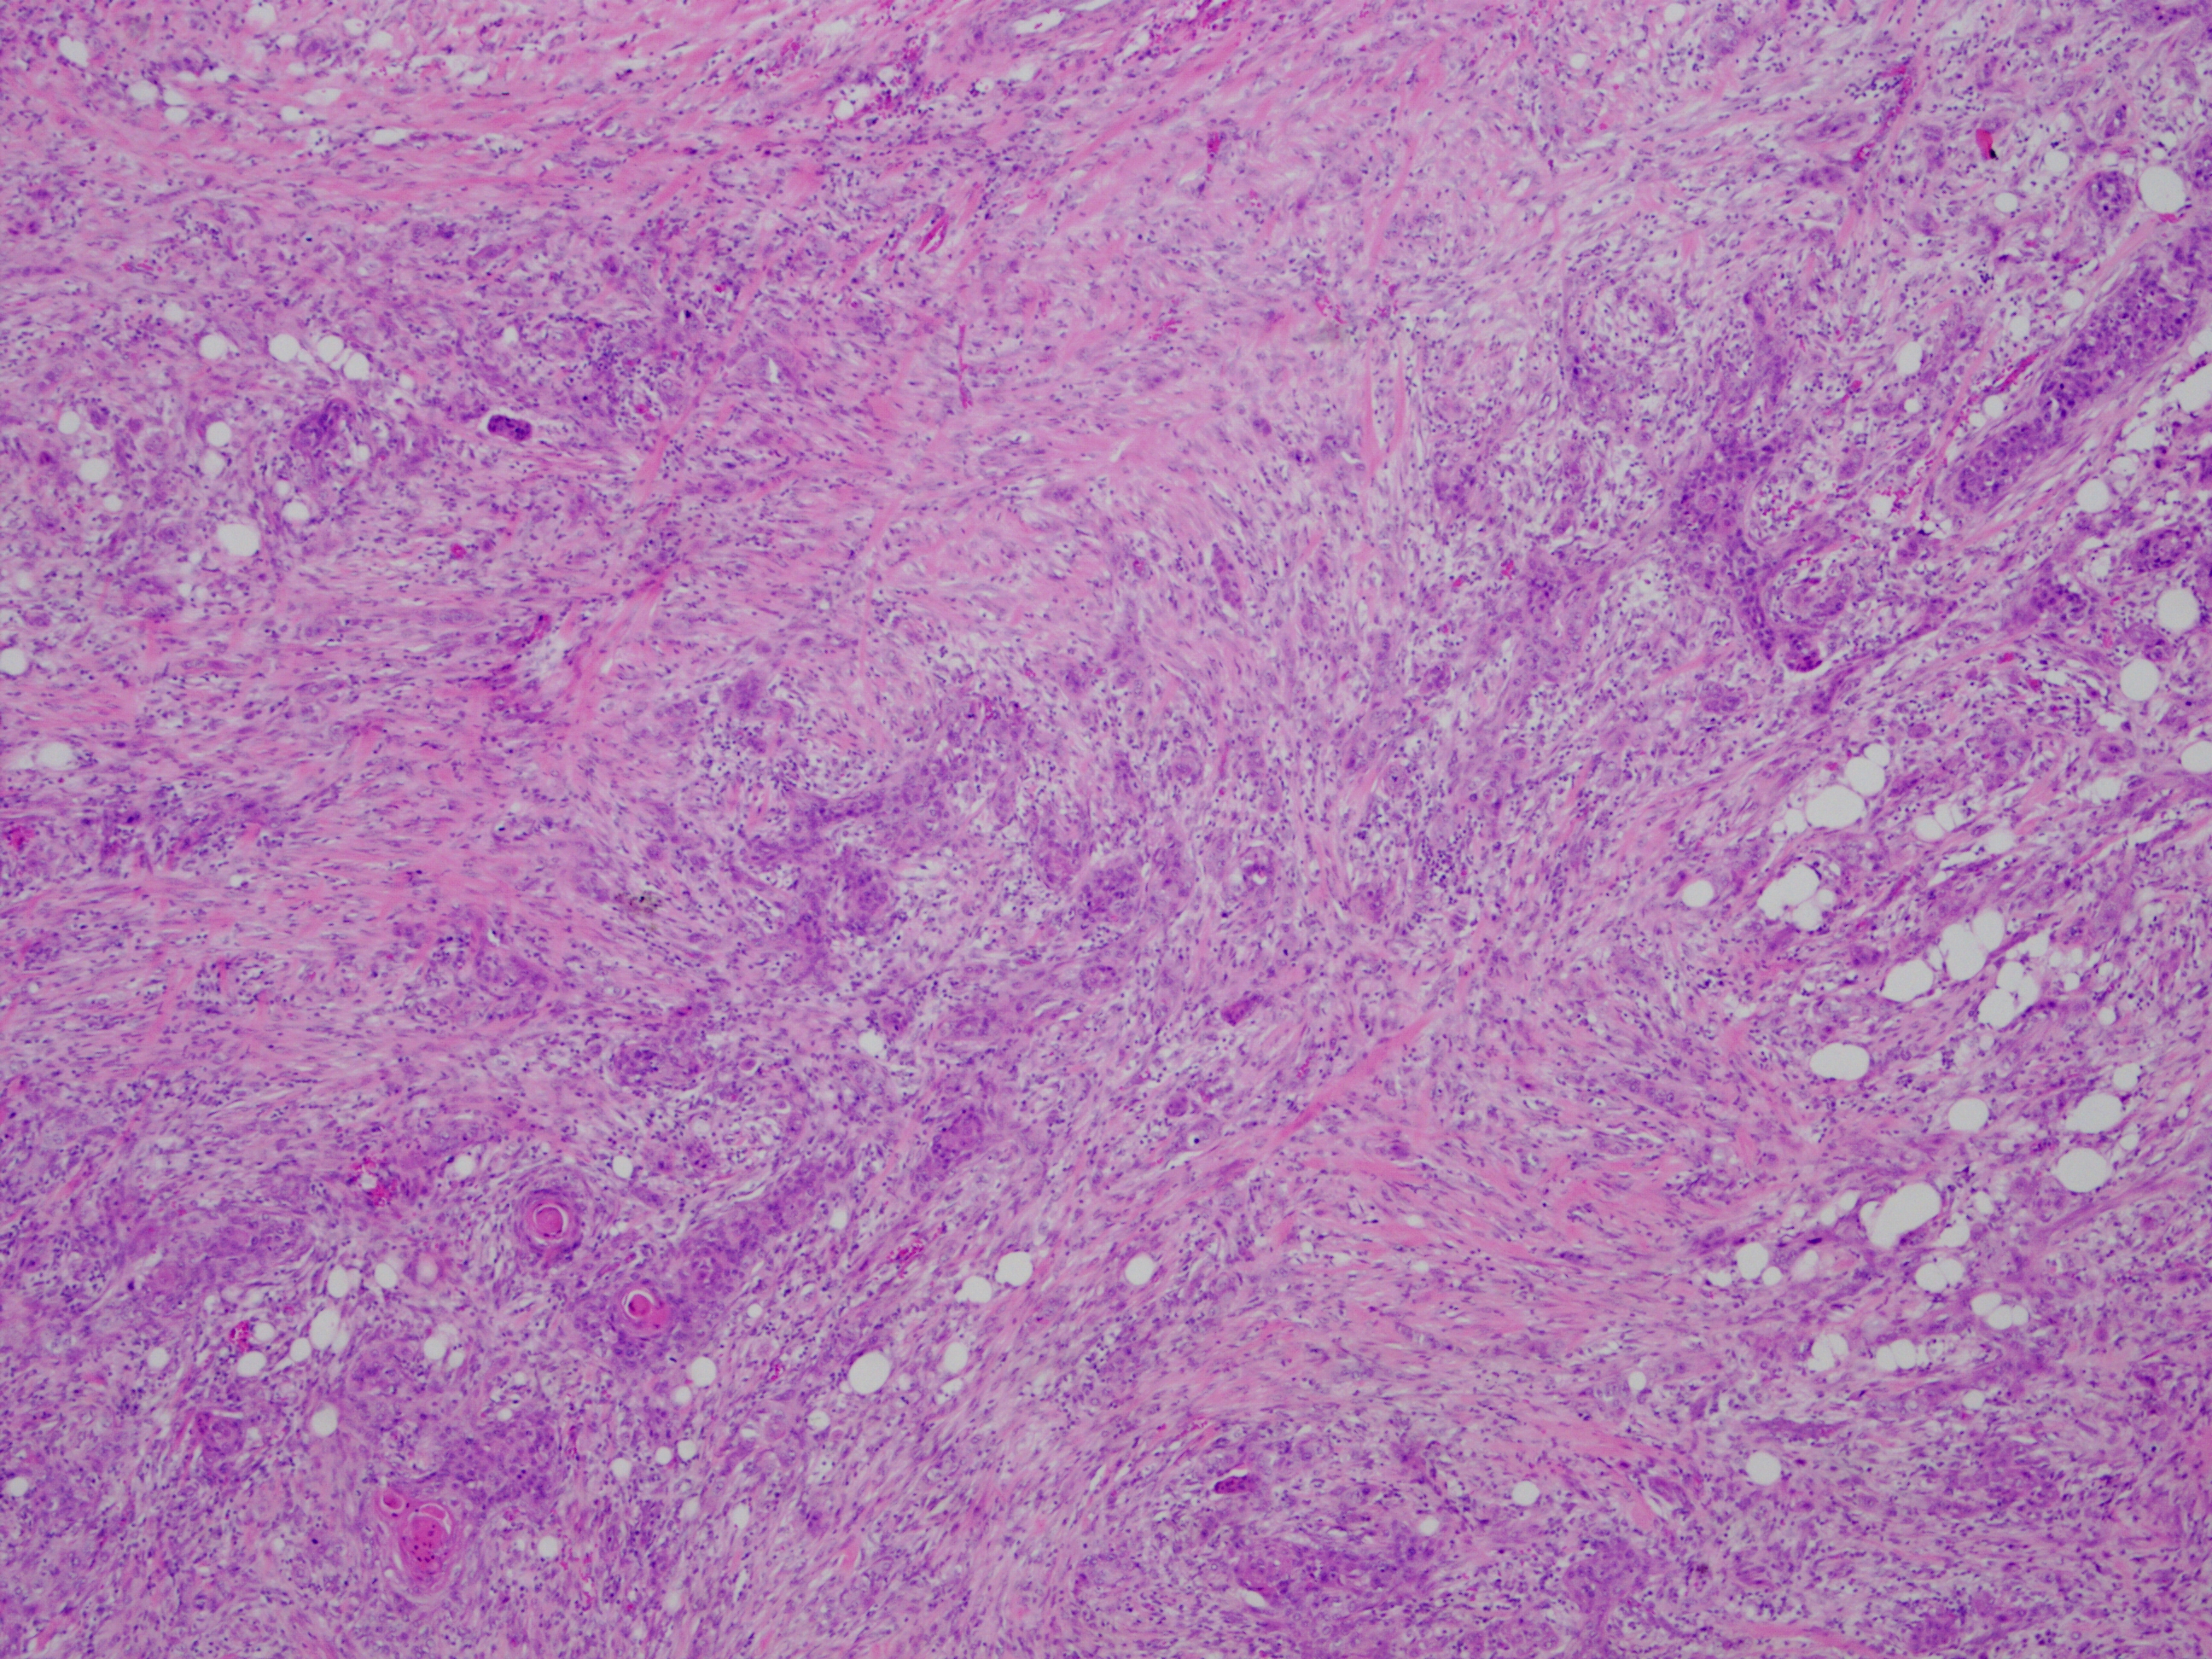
Figure 1. H&E, 4x objective.
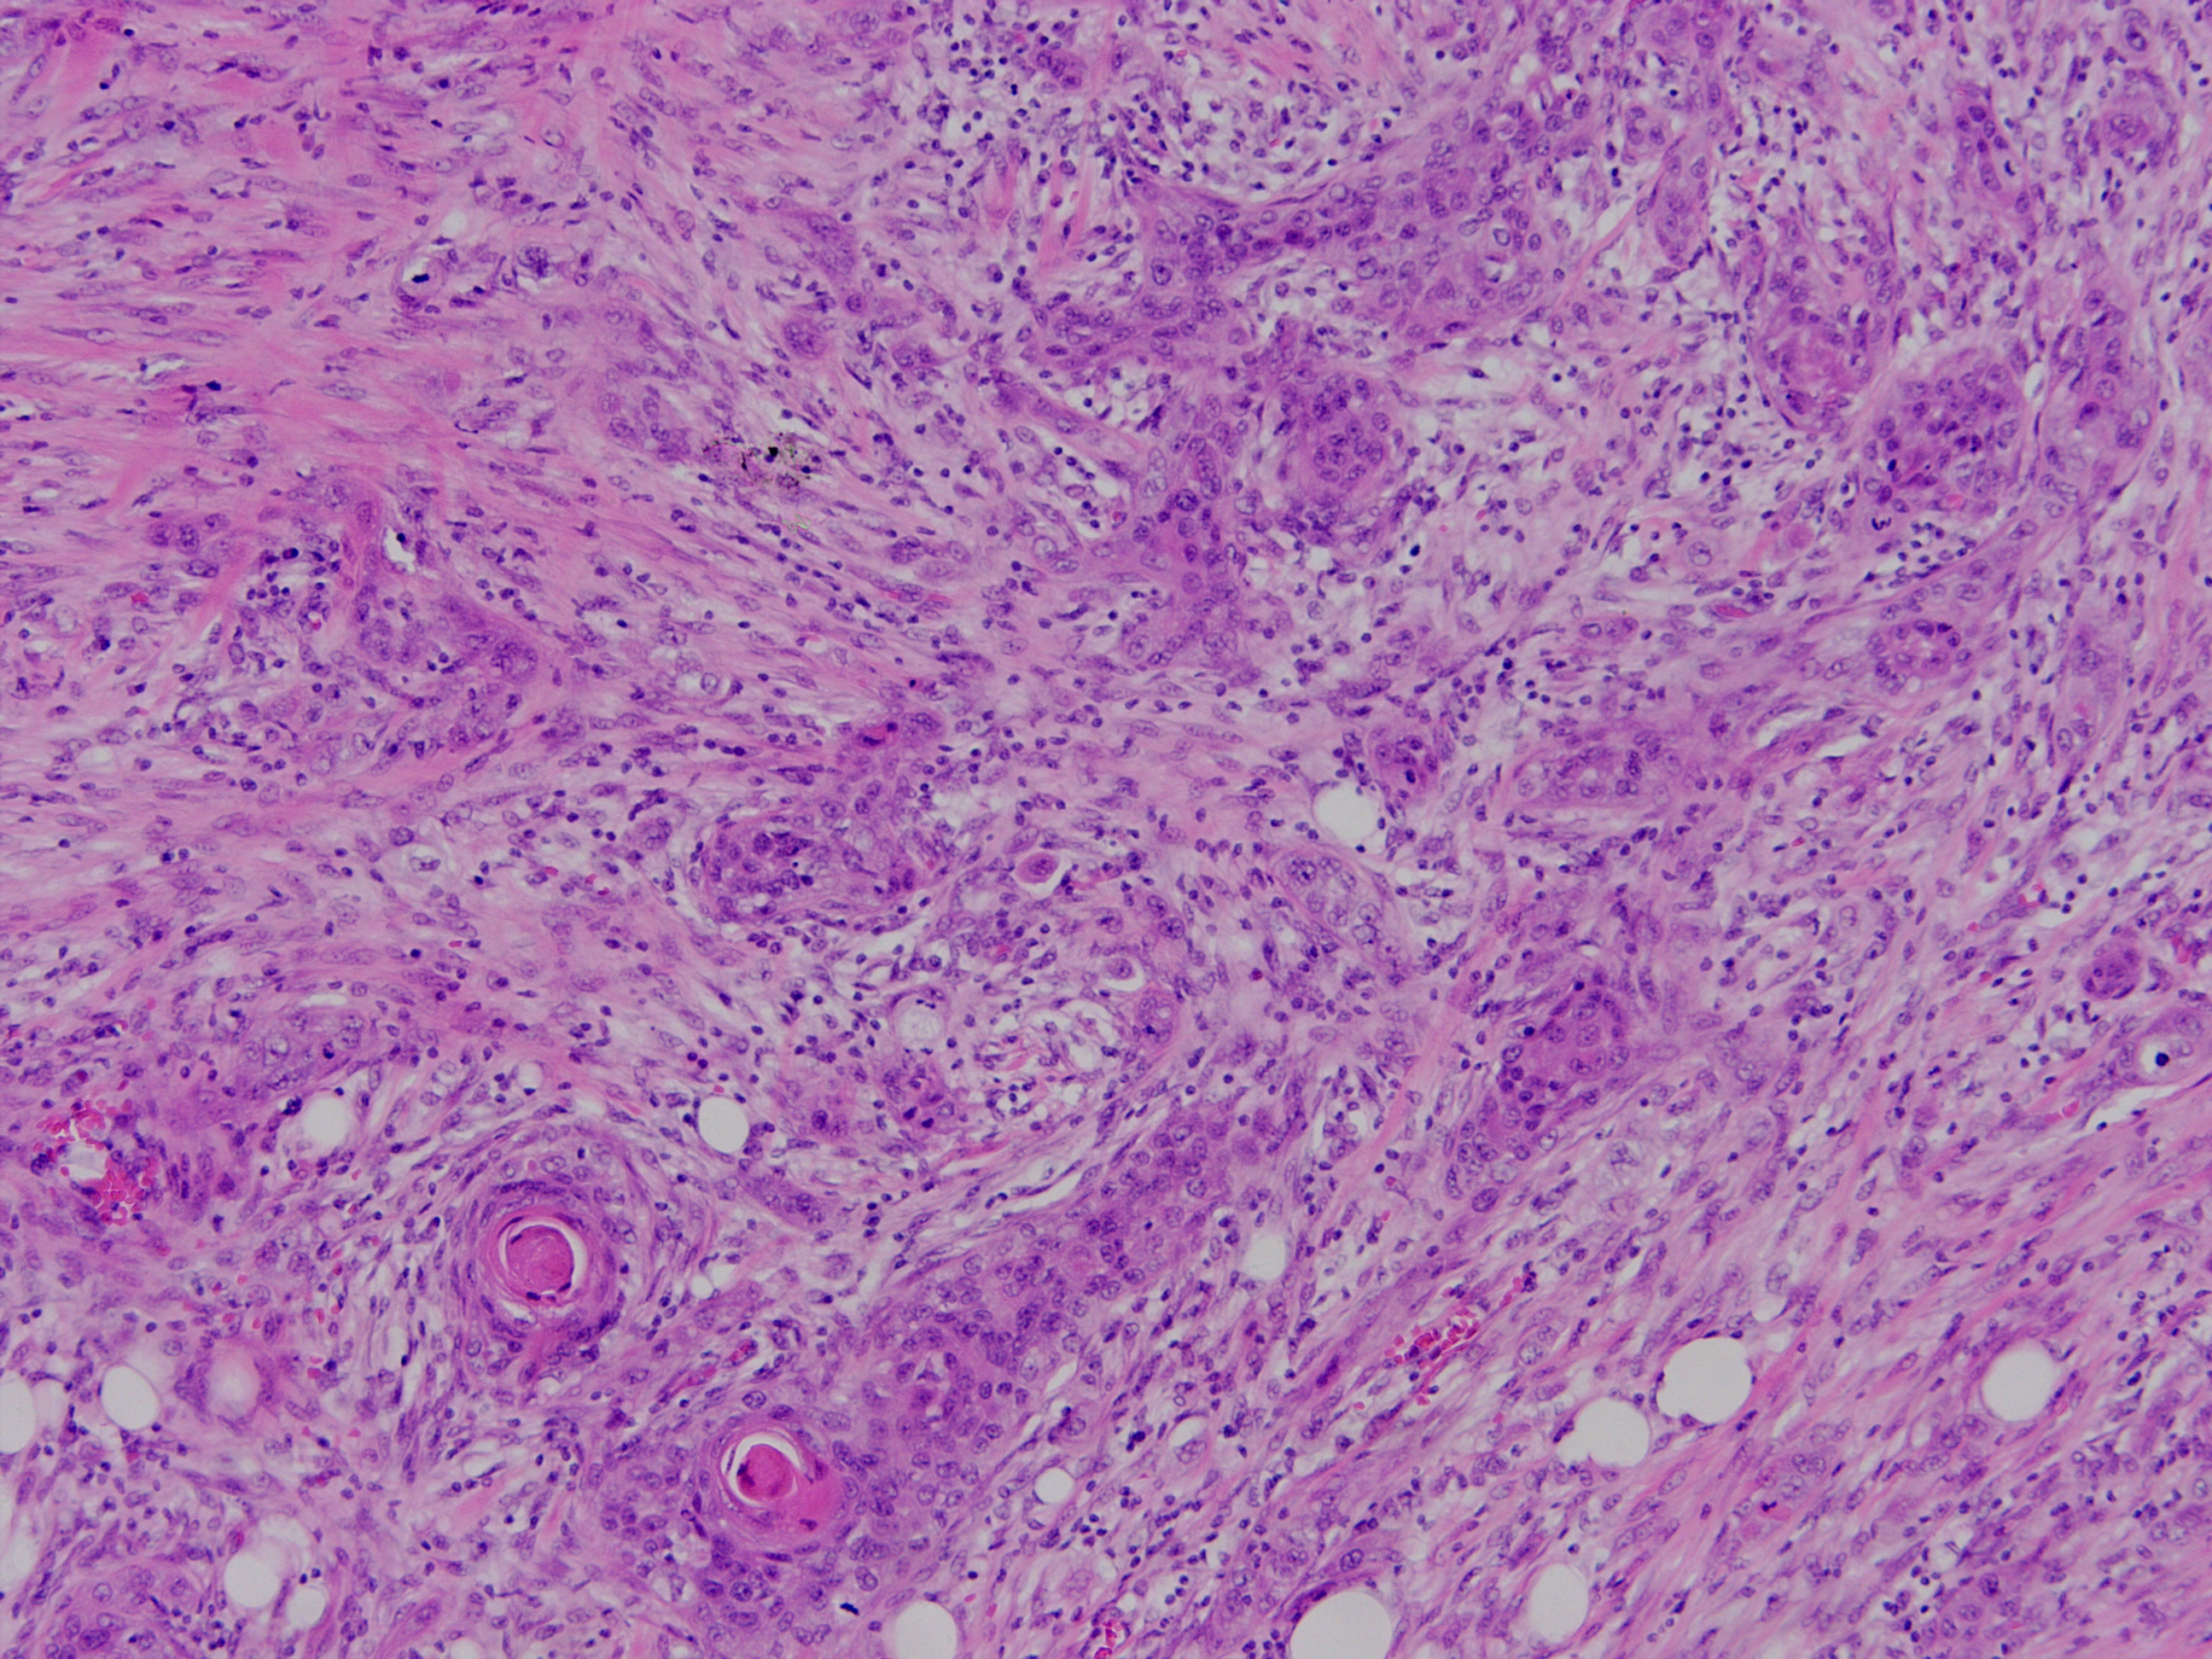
Figure 2. H&E, 10x objective.
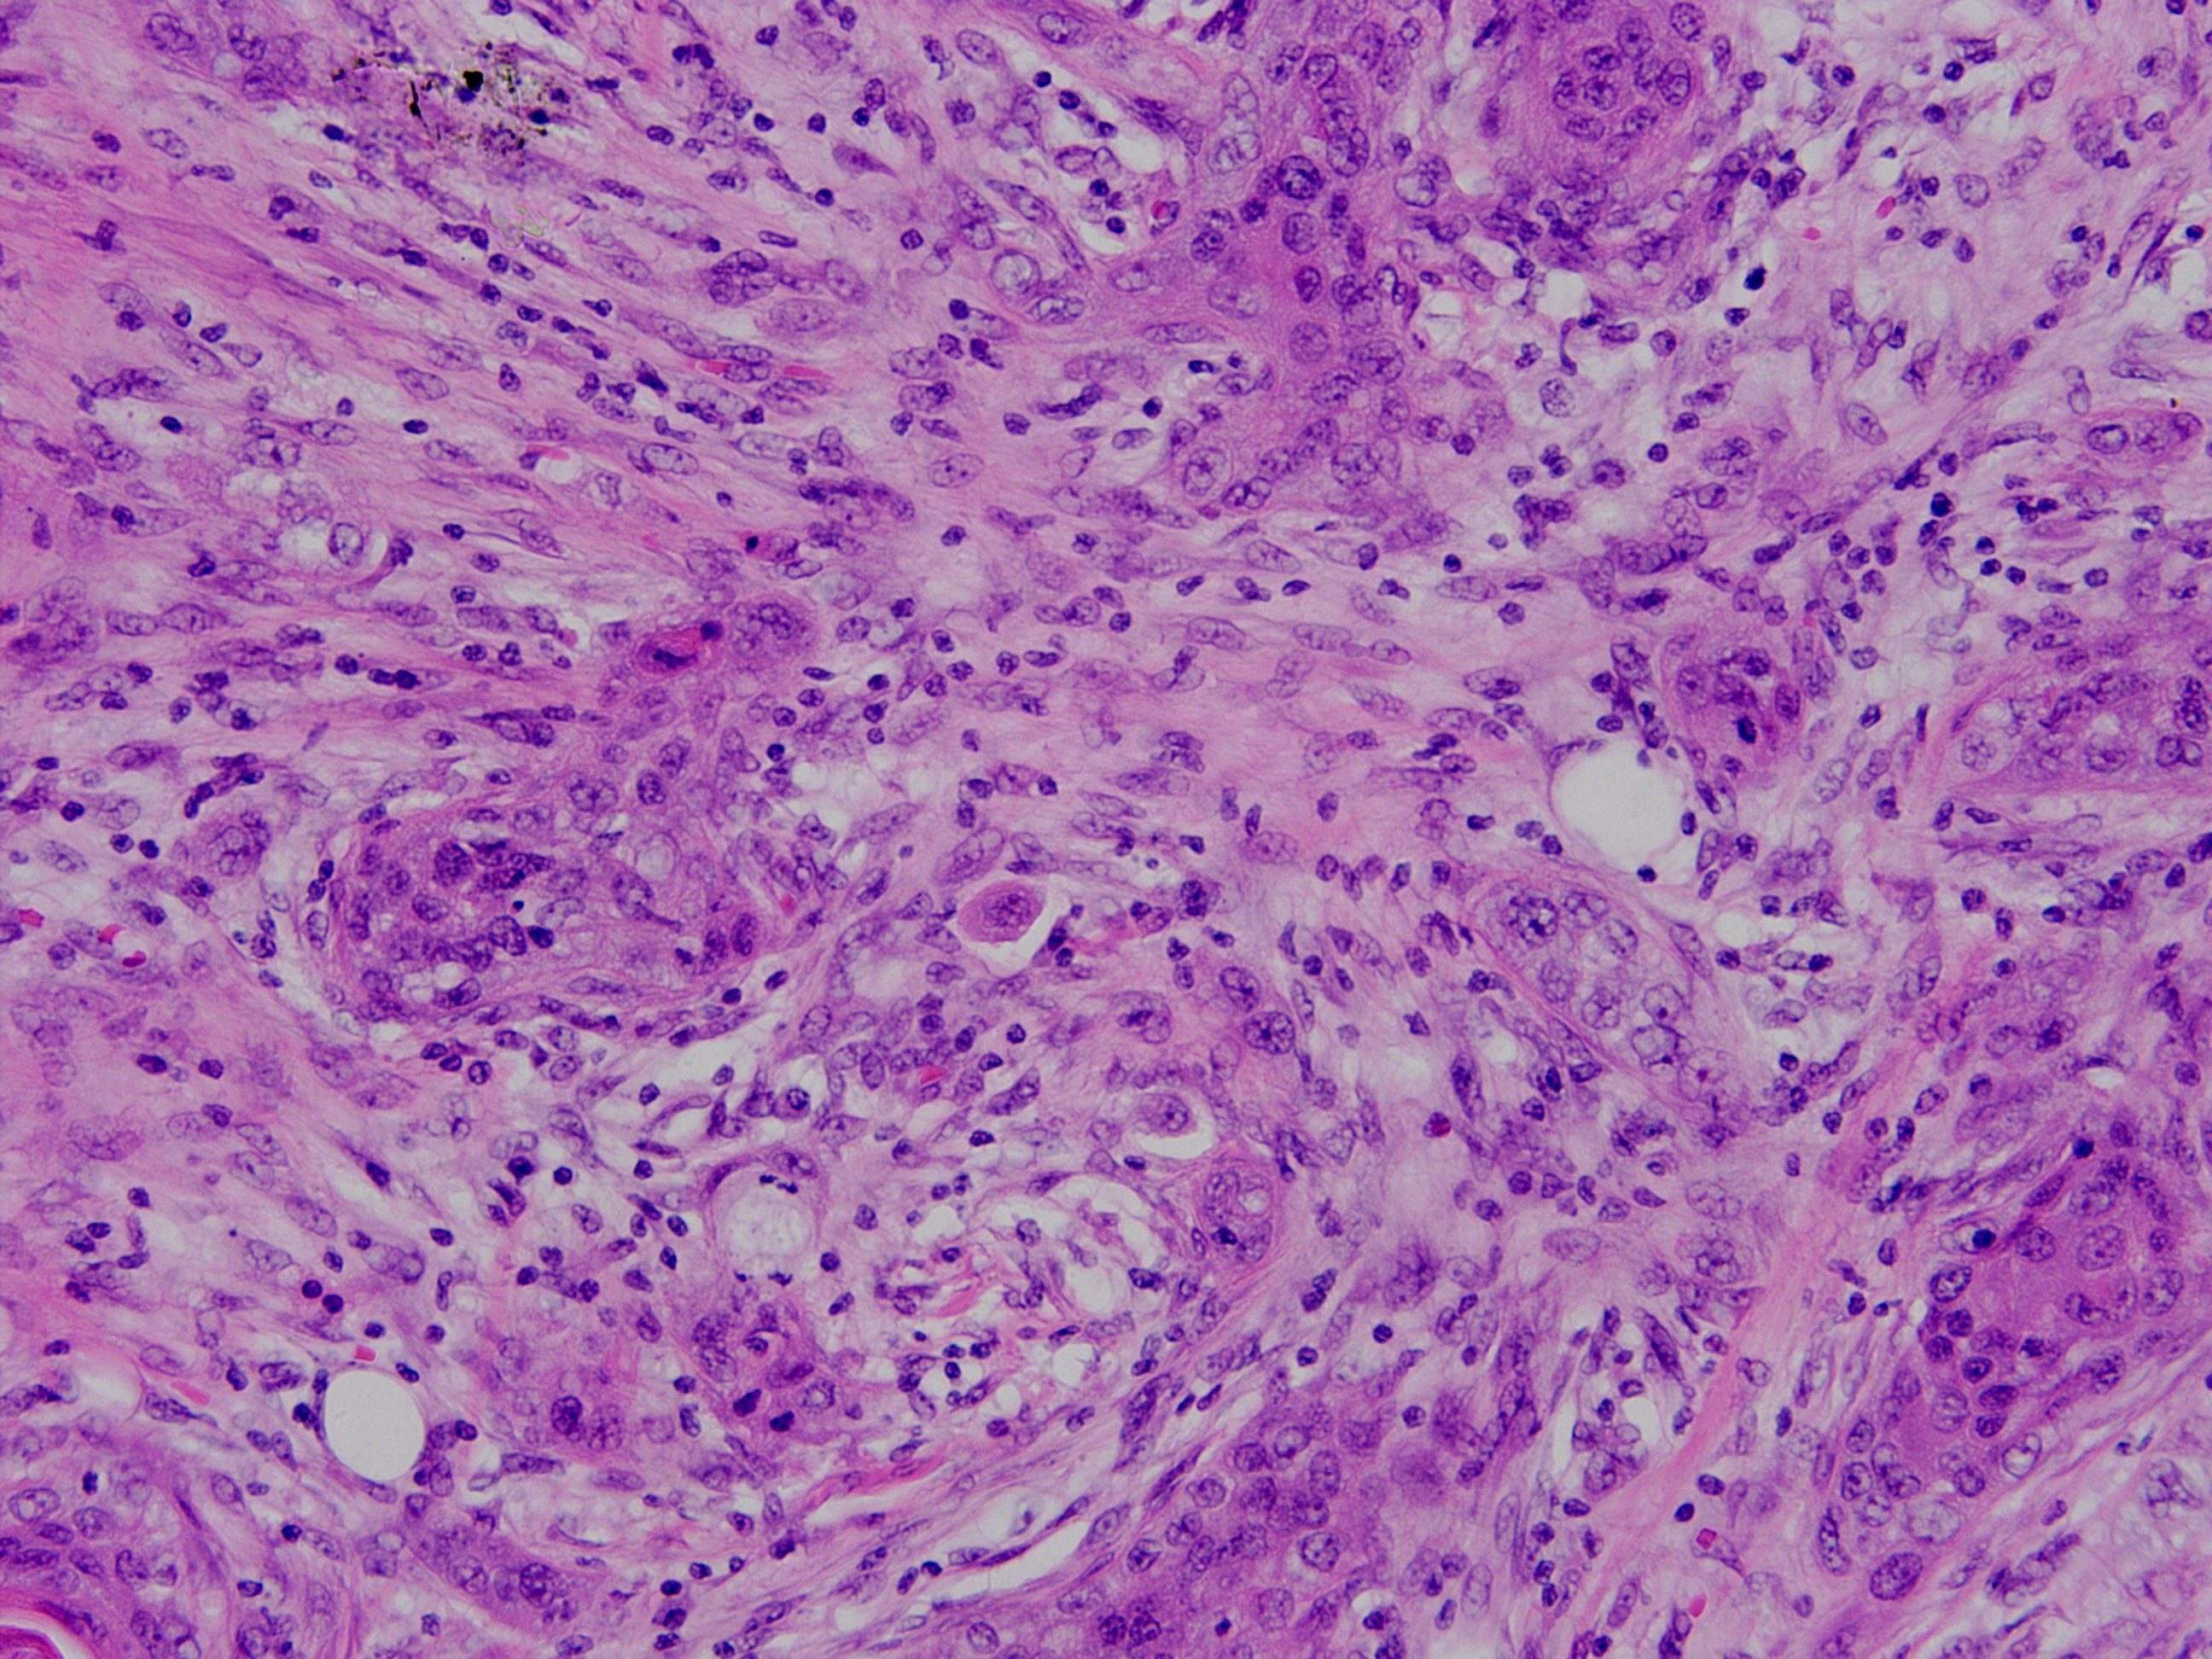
Figure 3. H&E, 20x objective.
Histology of a lesion of the tongue (H&E). The pathologist photographed the lesion.
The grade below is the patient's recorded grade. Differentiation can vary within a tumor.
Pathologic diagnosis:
Moderately differentiated squamous cell carcinoma (G2).